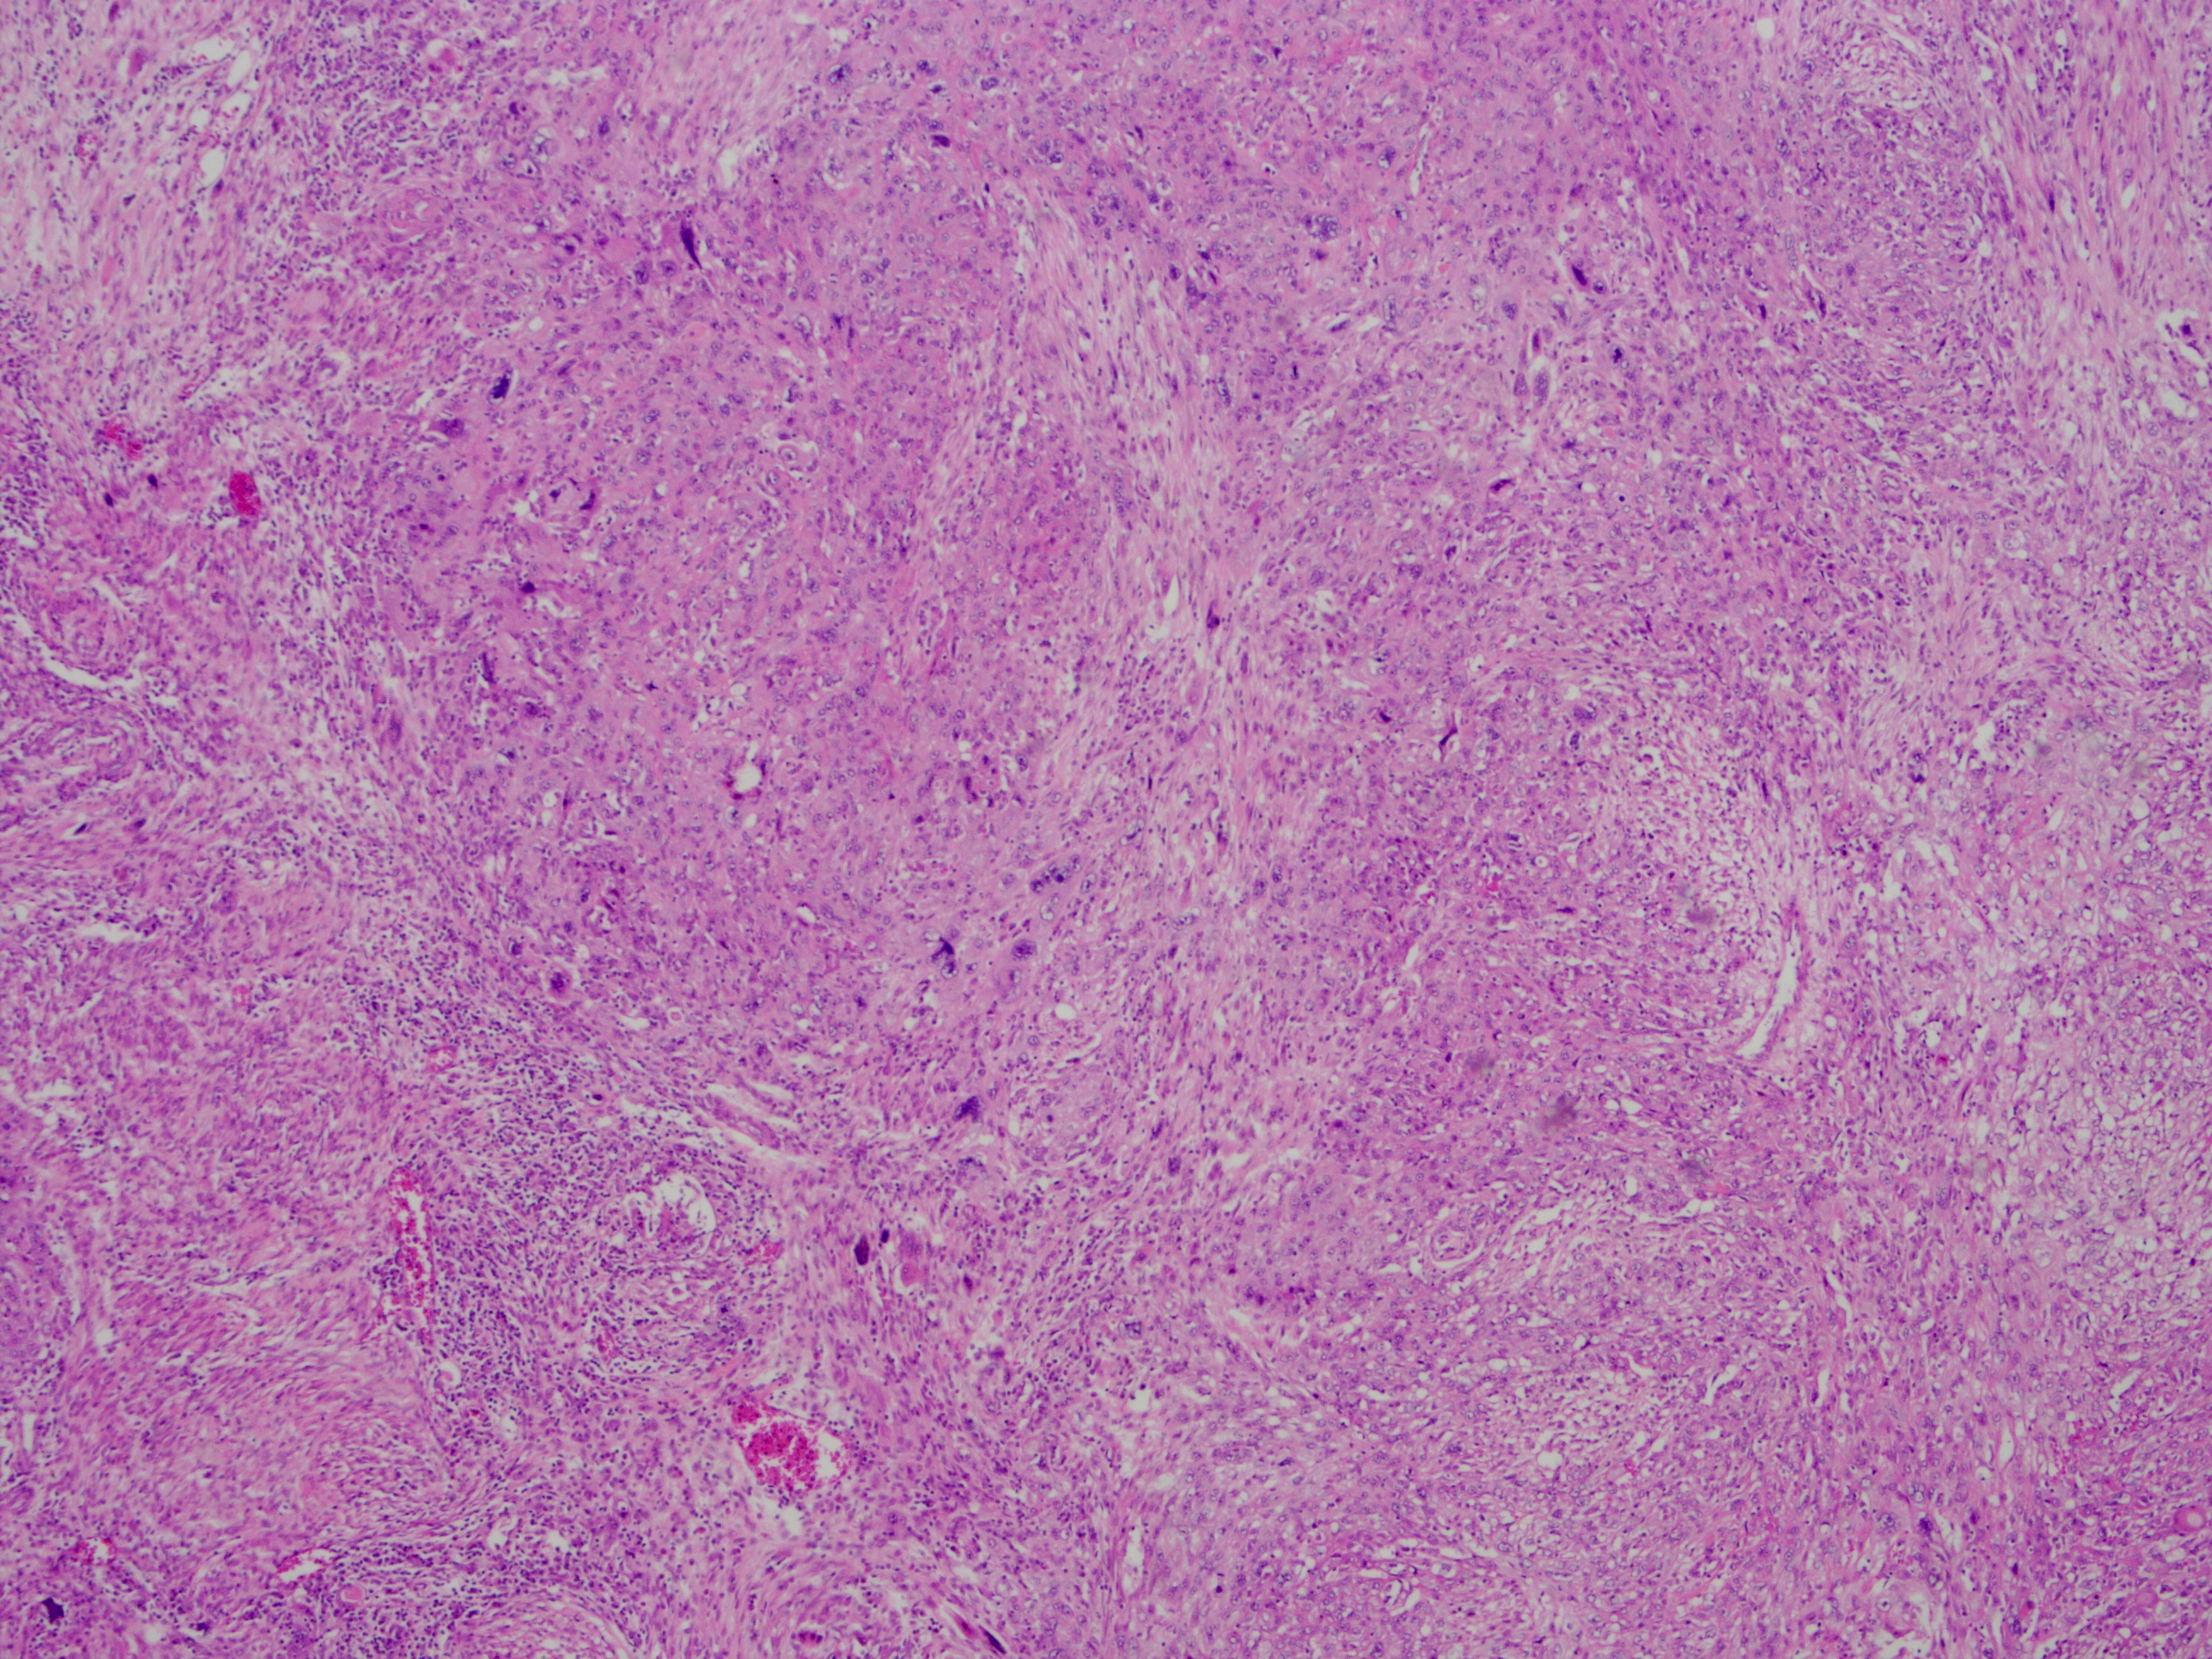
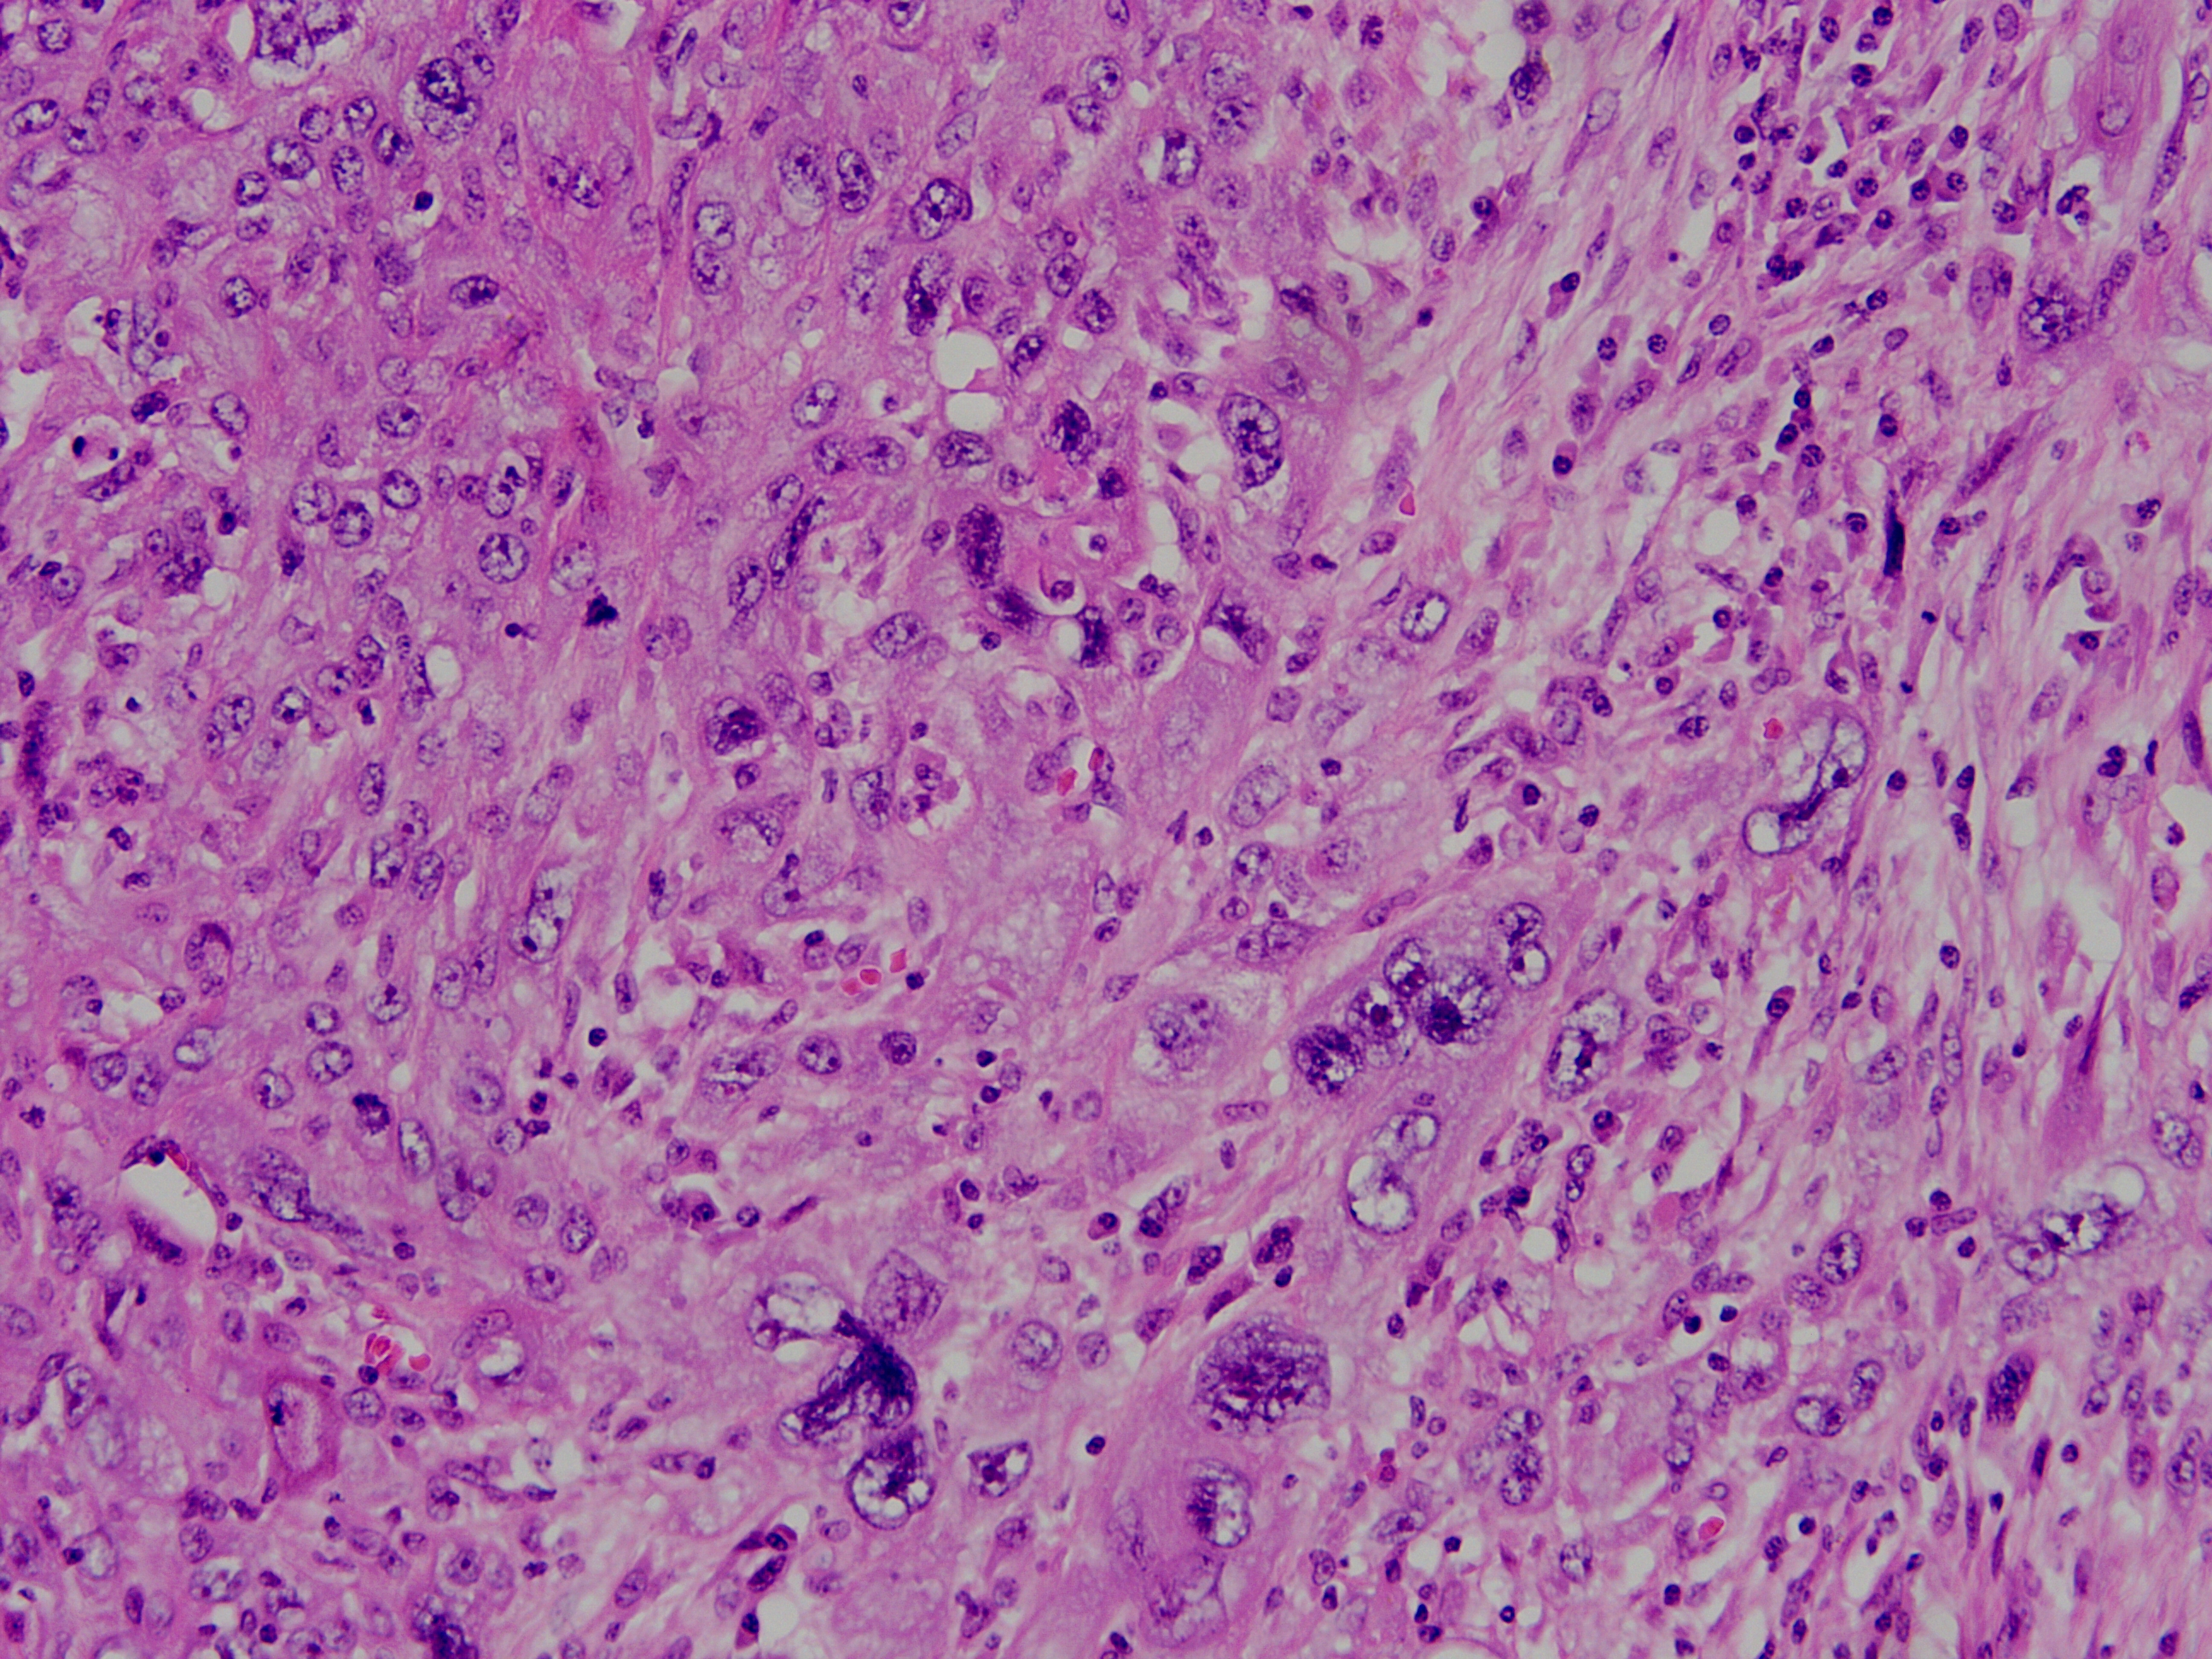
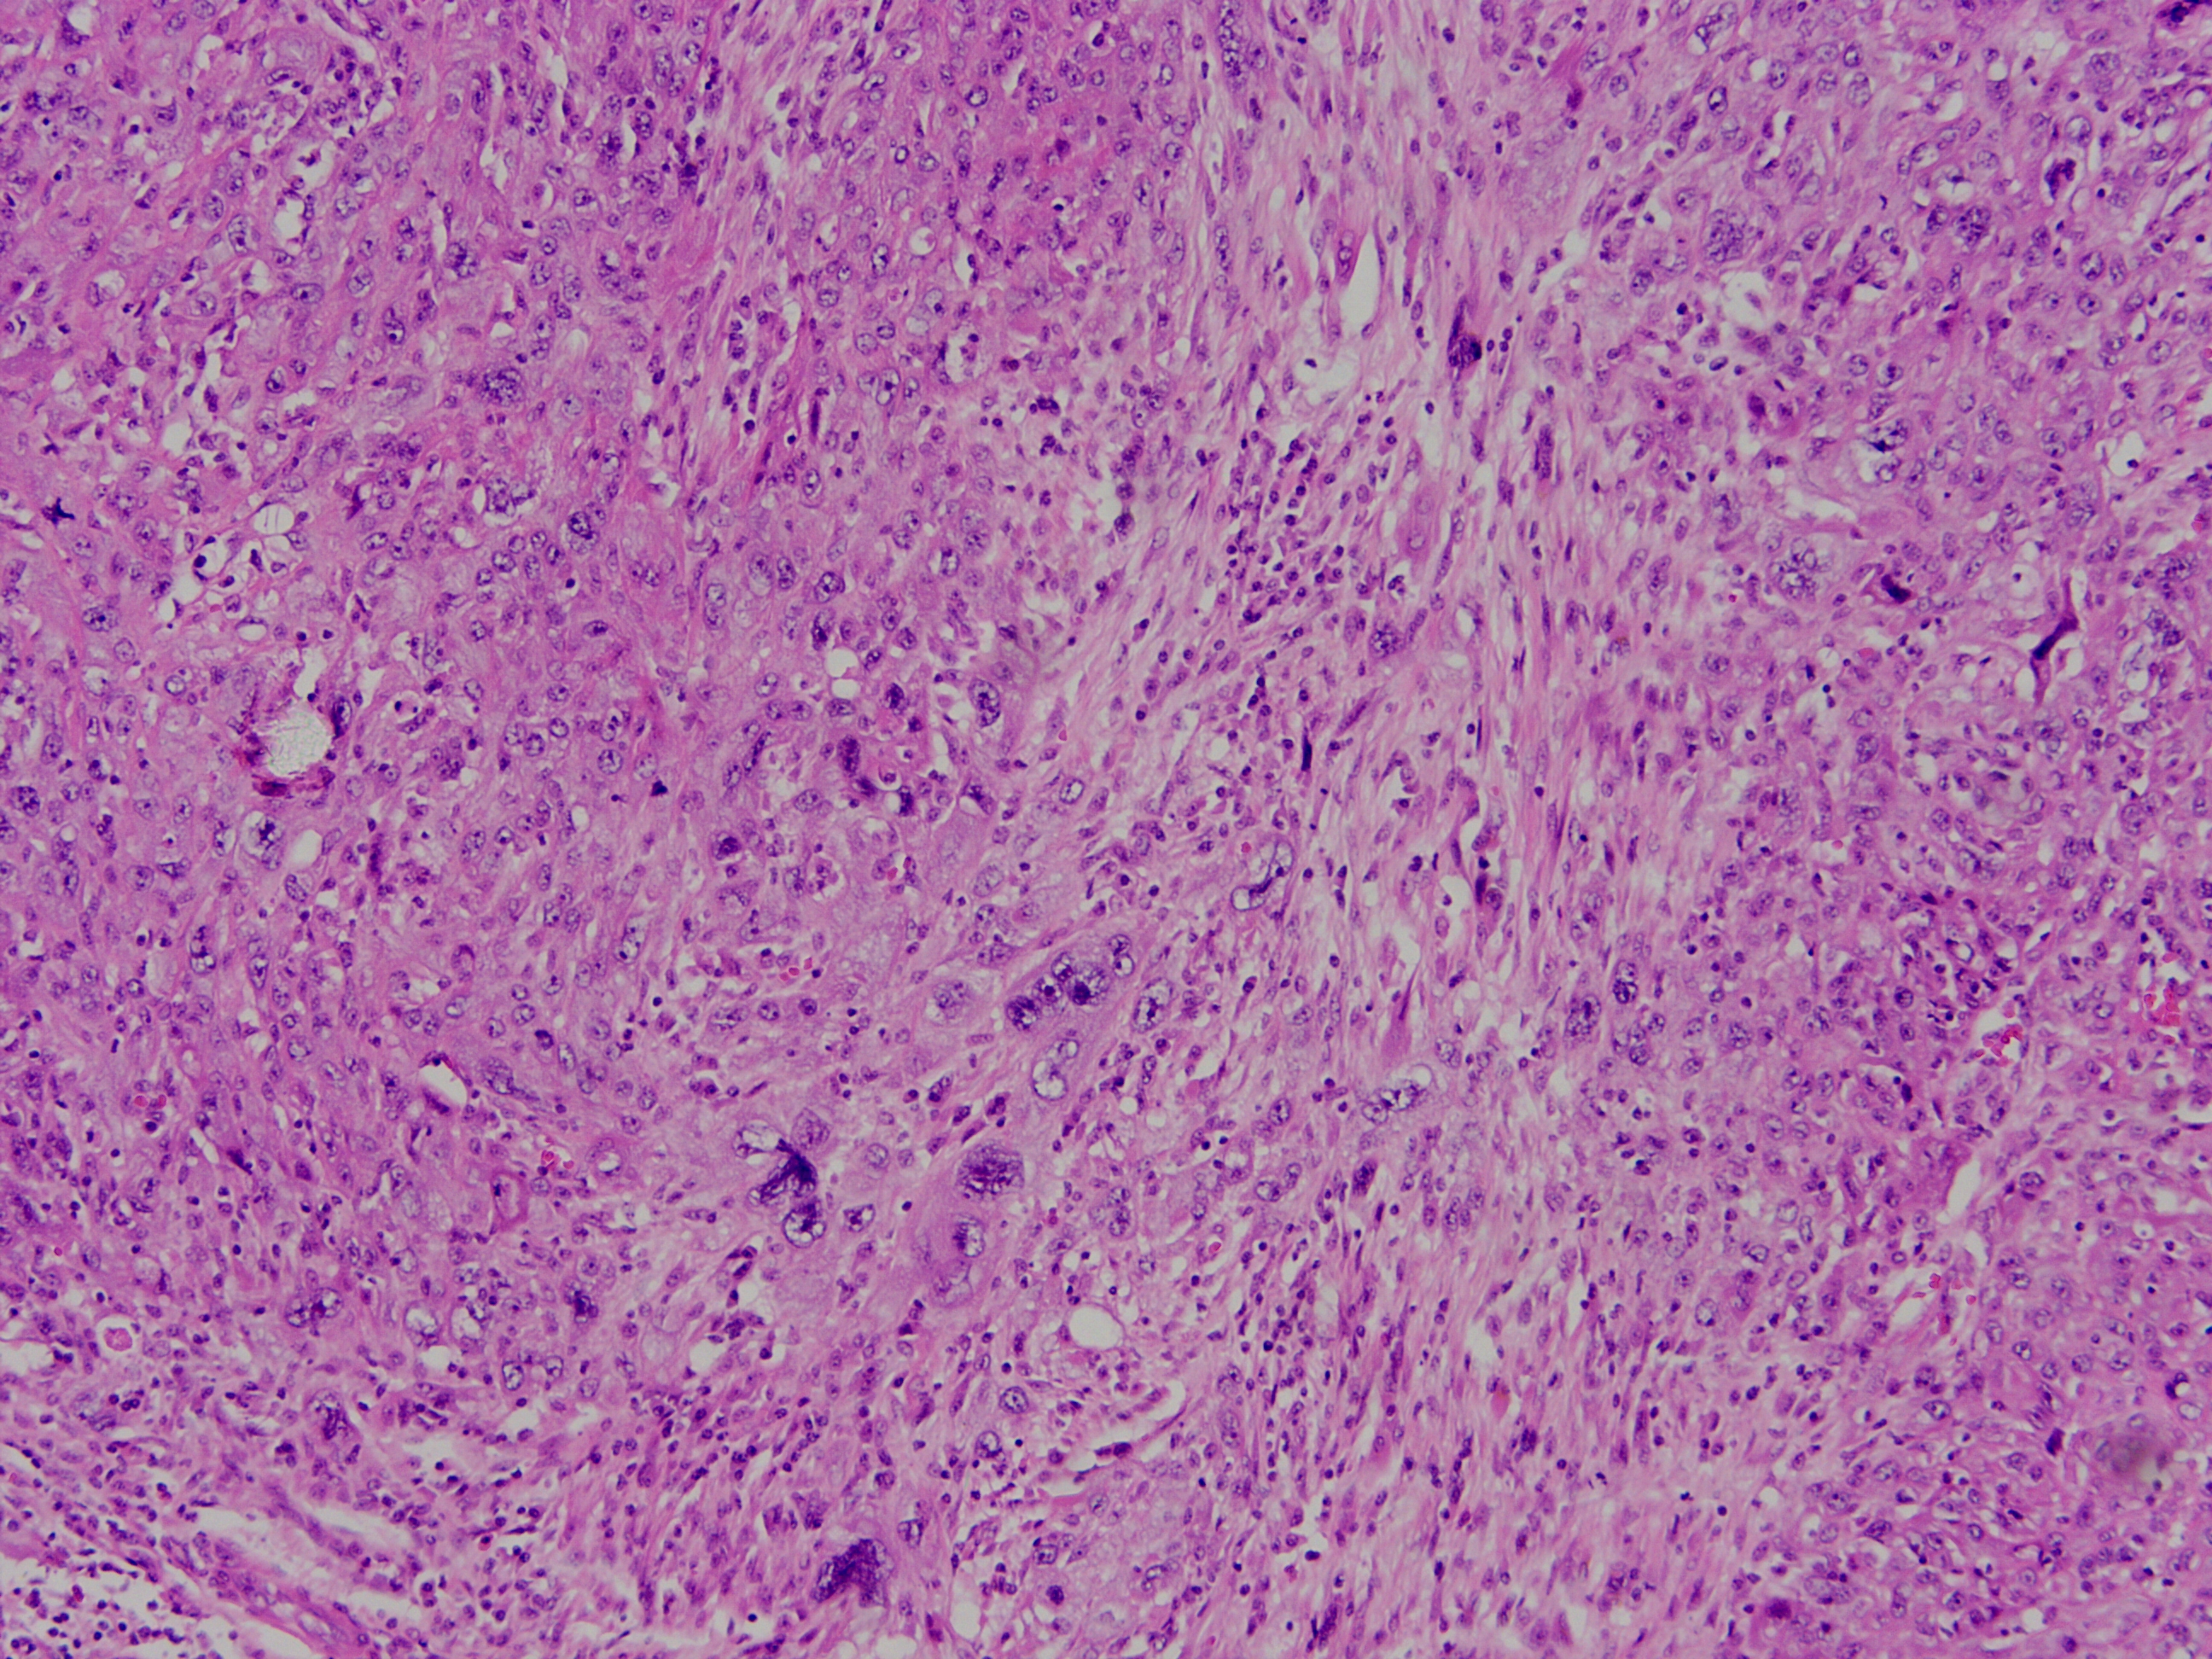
Formalin-fixed, paraffin-embedded tissue from the tongue, stained with H&E; three views of one area from the core of the tumor at total magnifications of 40×, 200× and 100×, in that order.
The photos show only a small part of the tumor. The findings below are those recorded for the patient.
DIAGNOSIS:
Oral squamous cell carcinoma, poorly differentiated.
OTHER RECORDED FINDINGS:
The record also documents perineural invasion and regional lymph node metastasis. There is no record of vascular invasion. The surgical margin was negative.